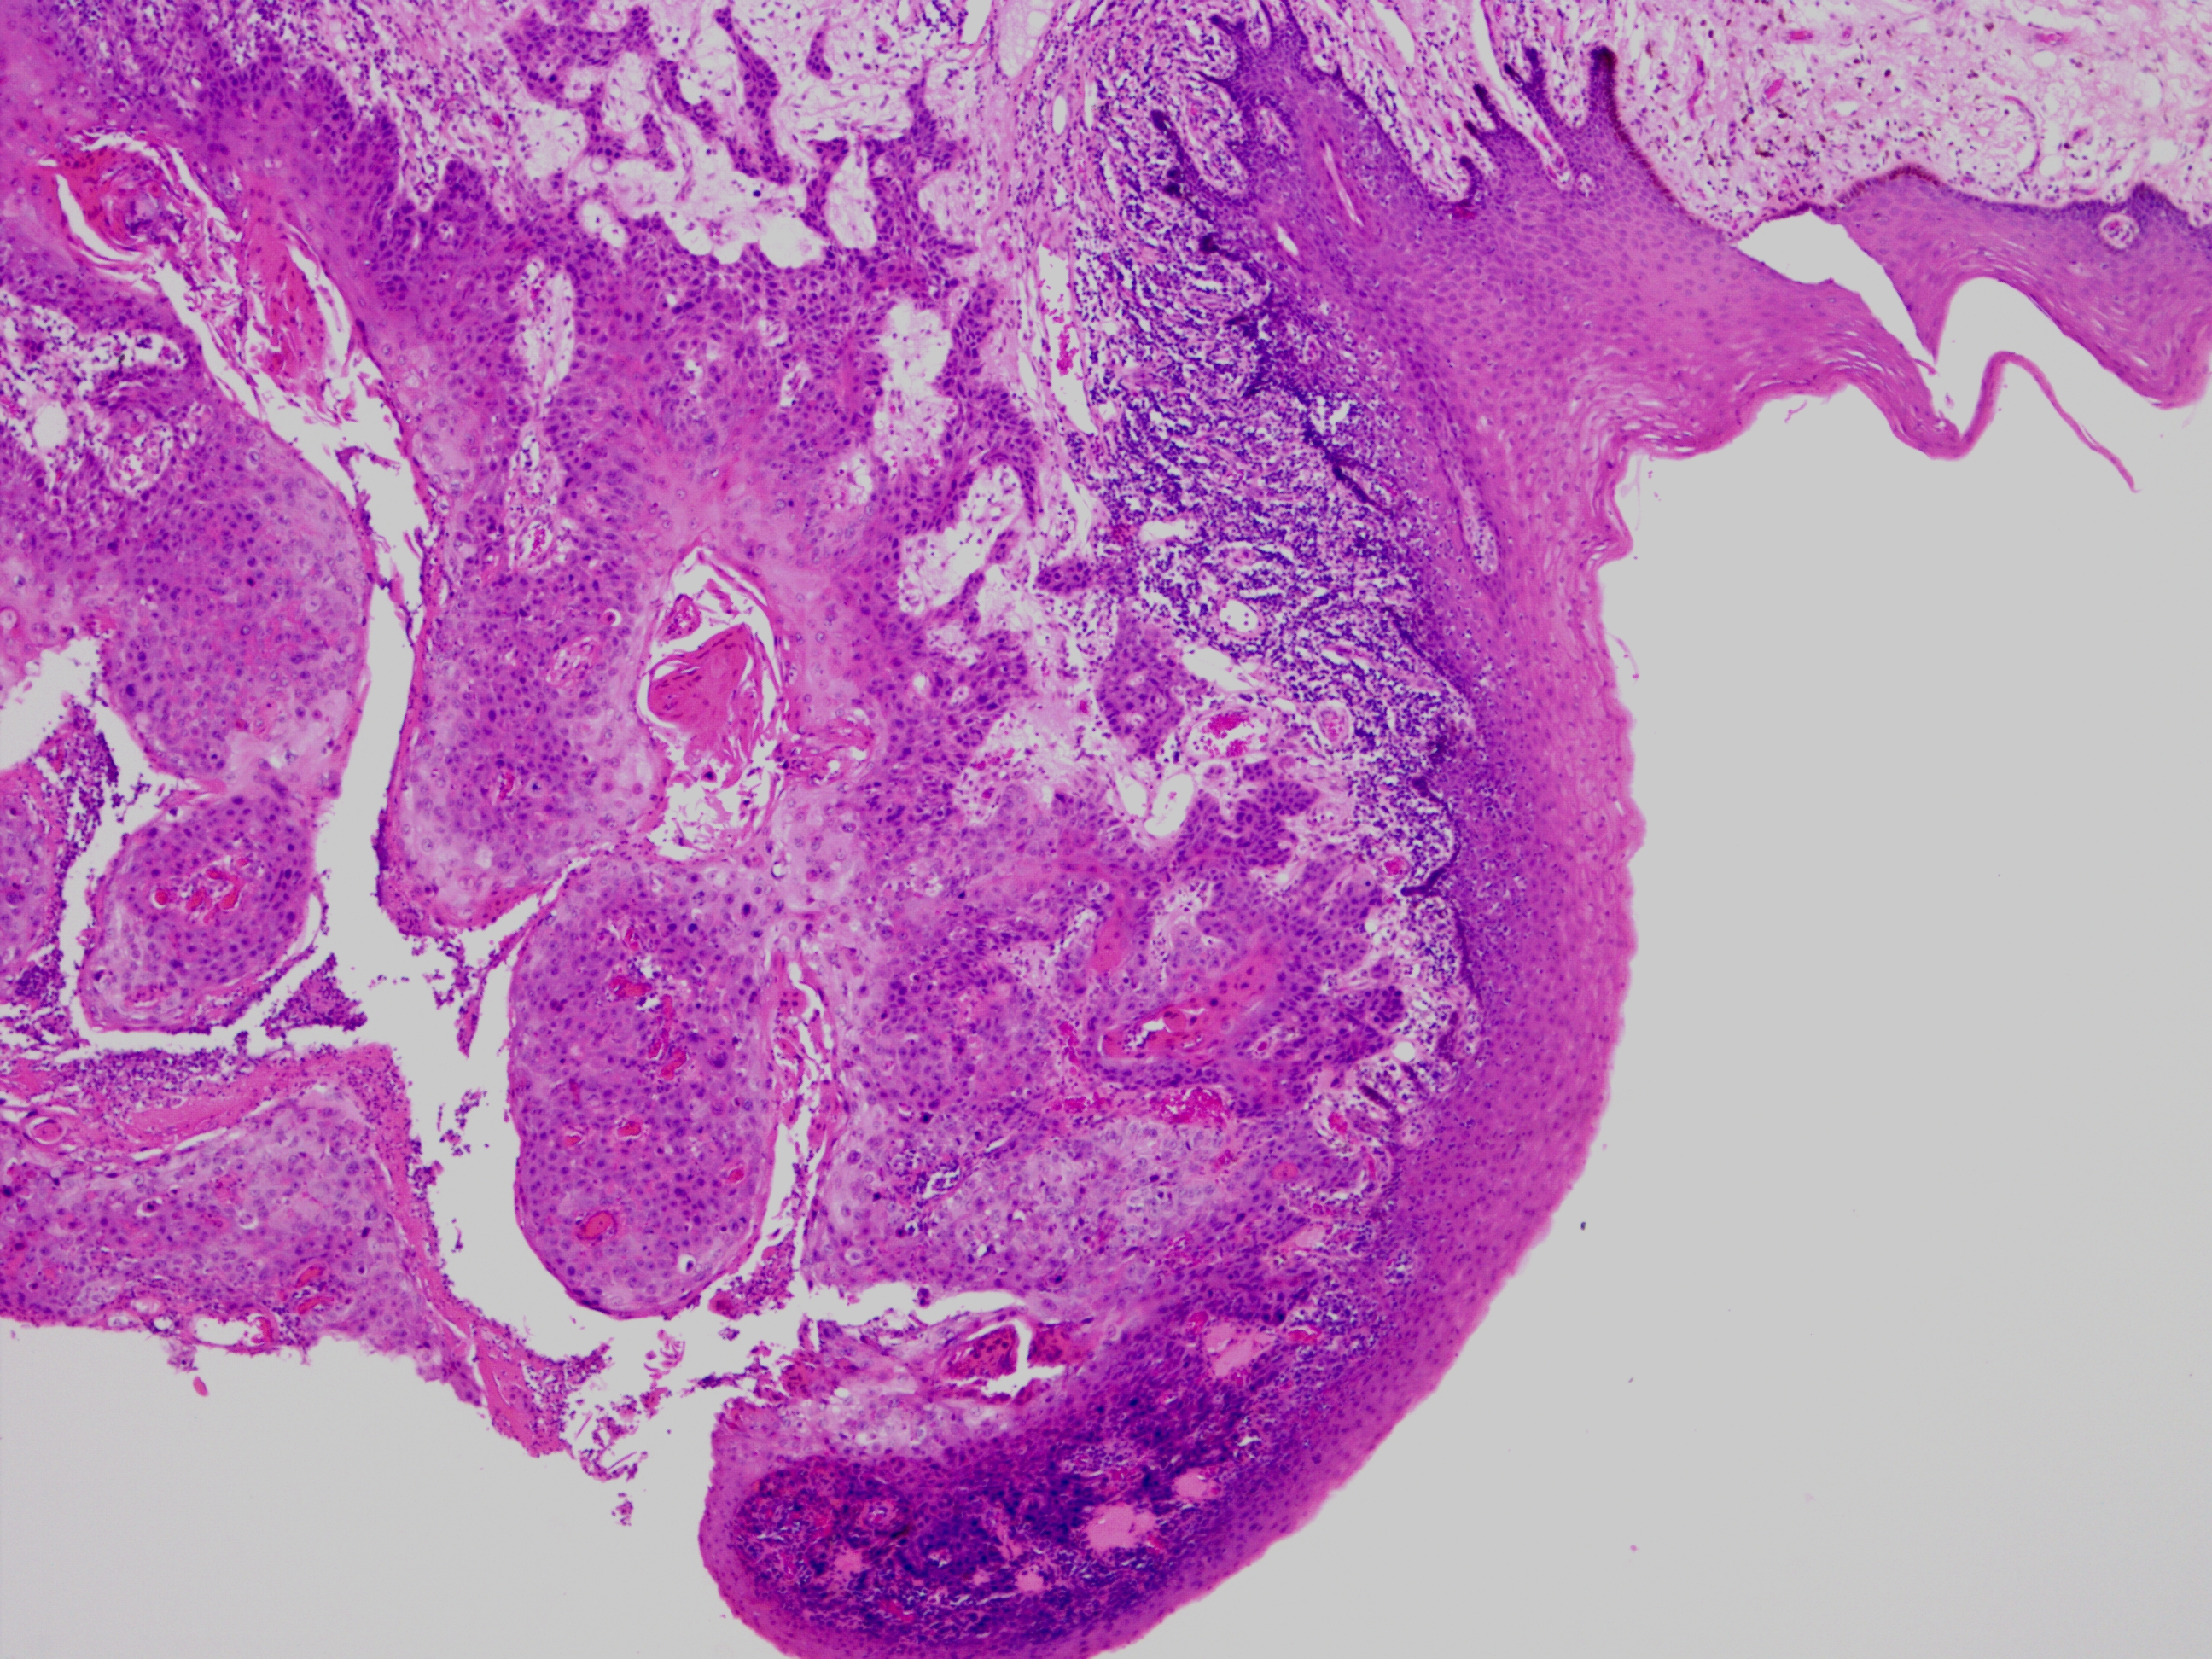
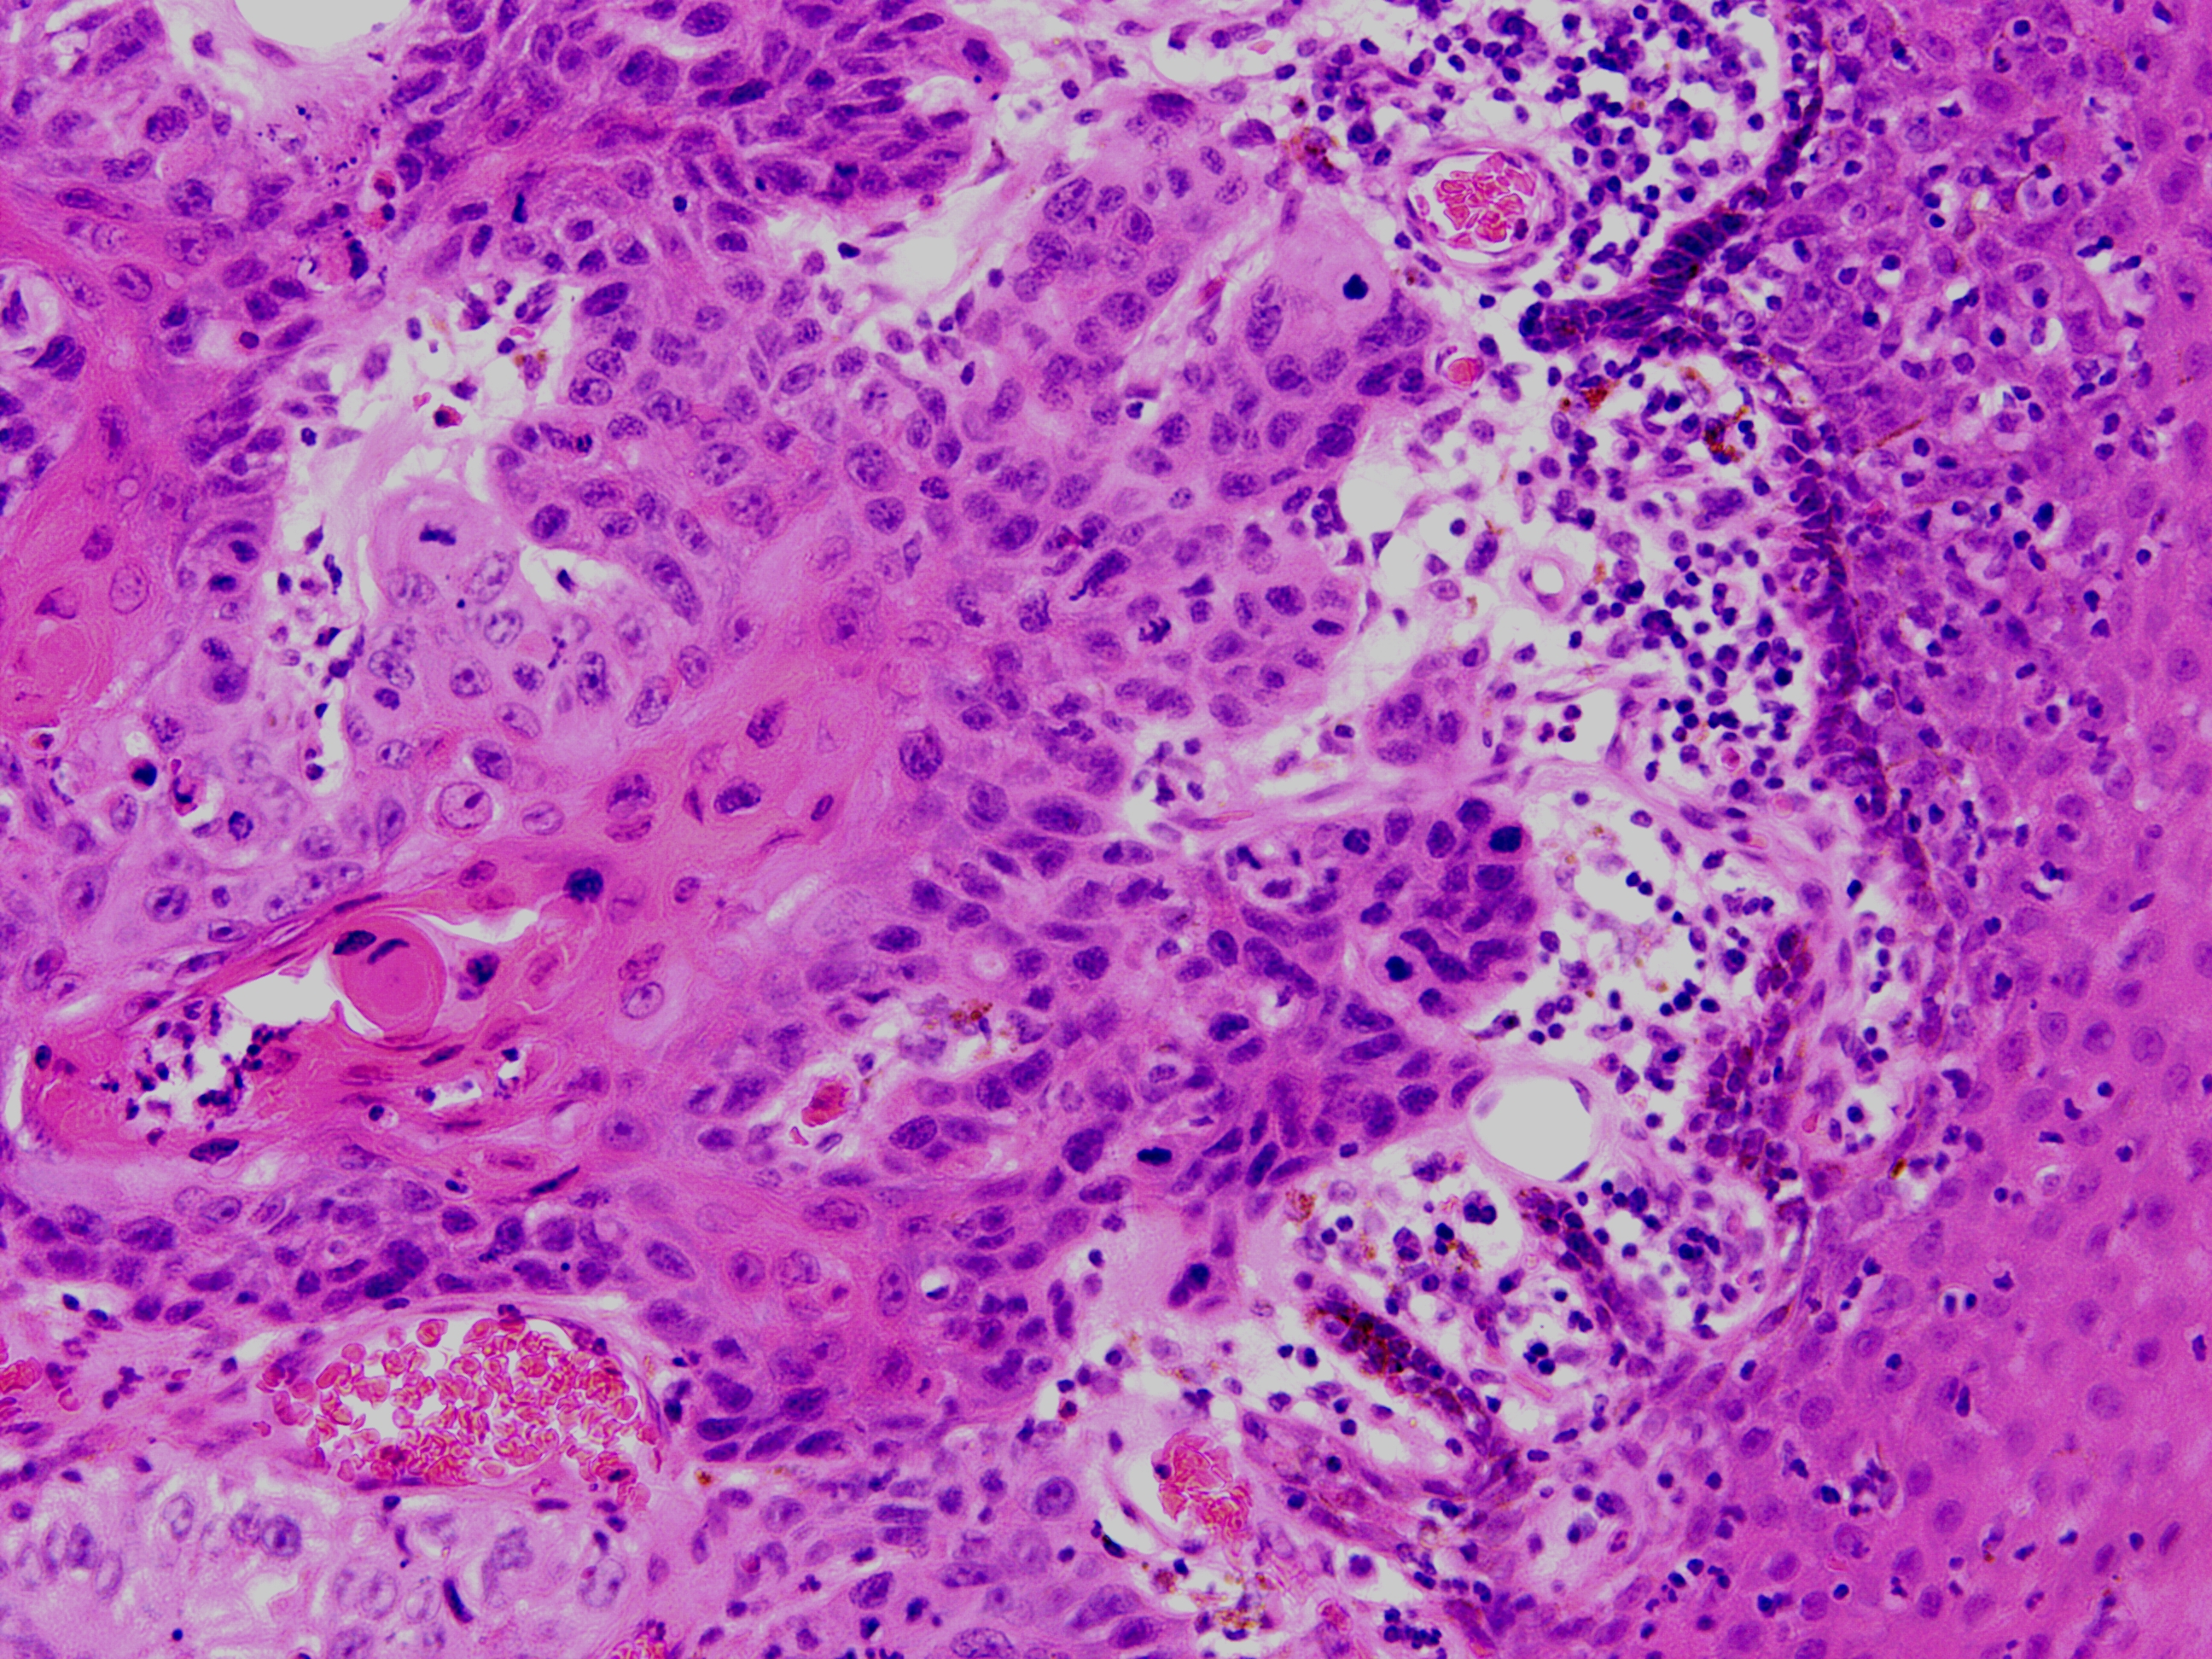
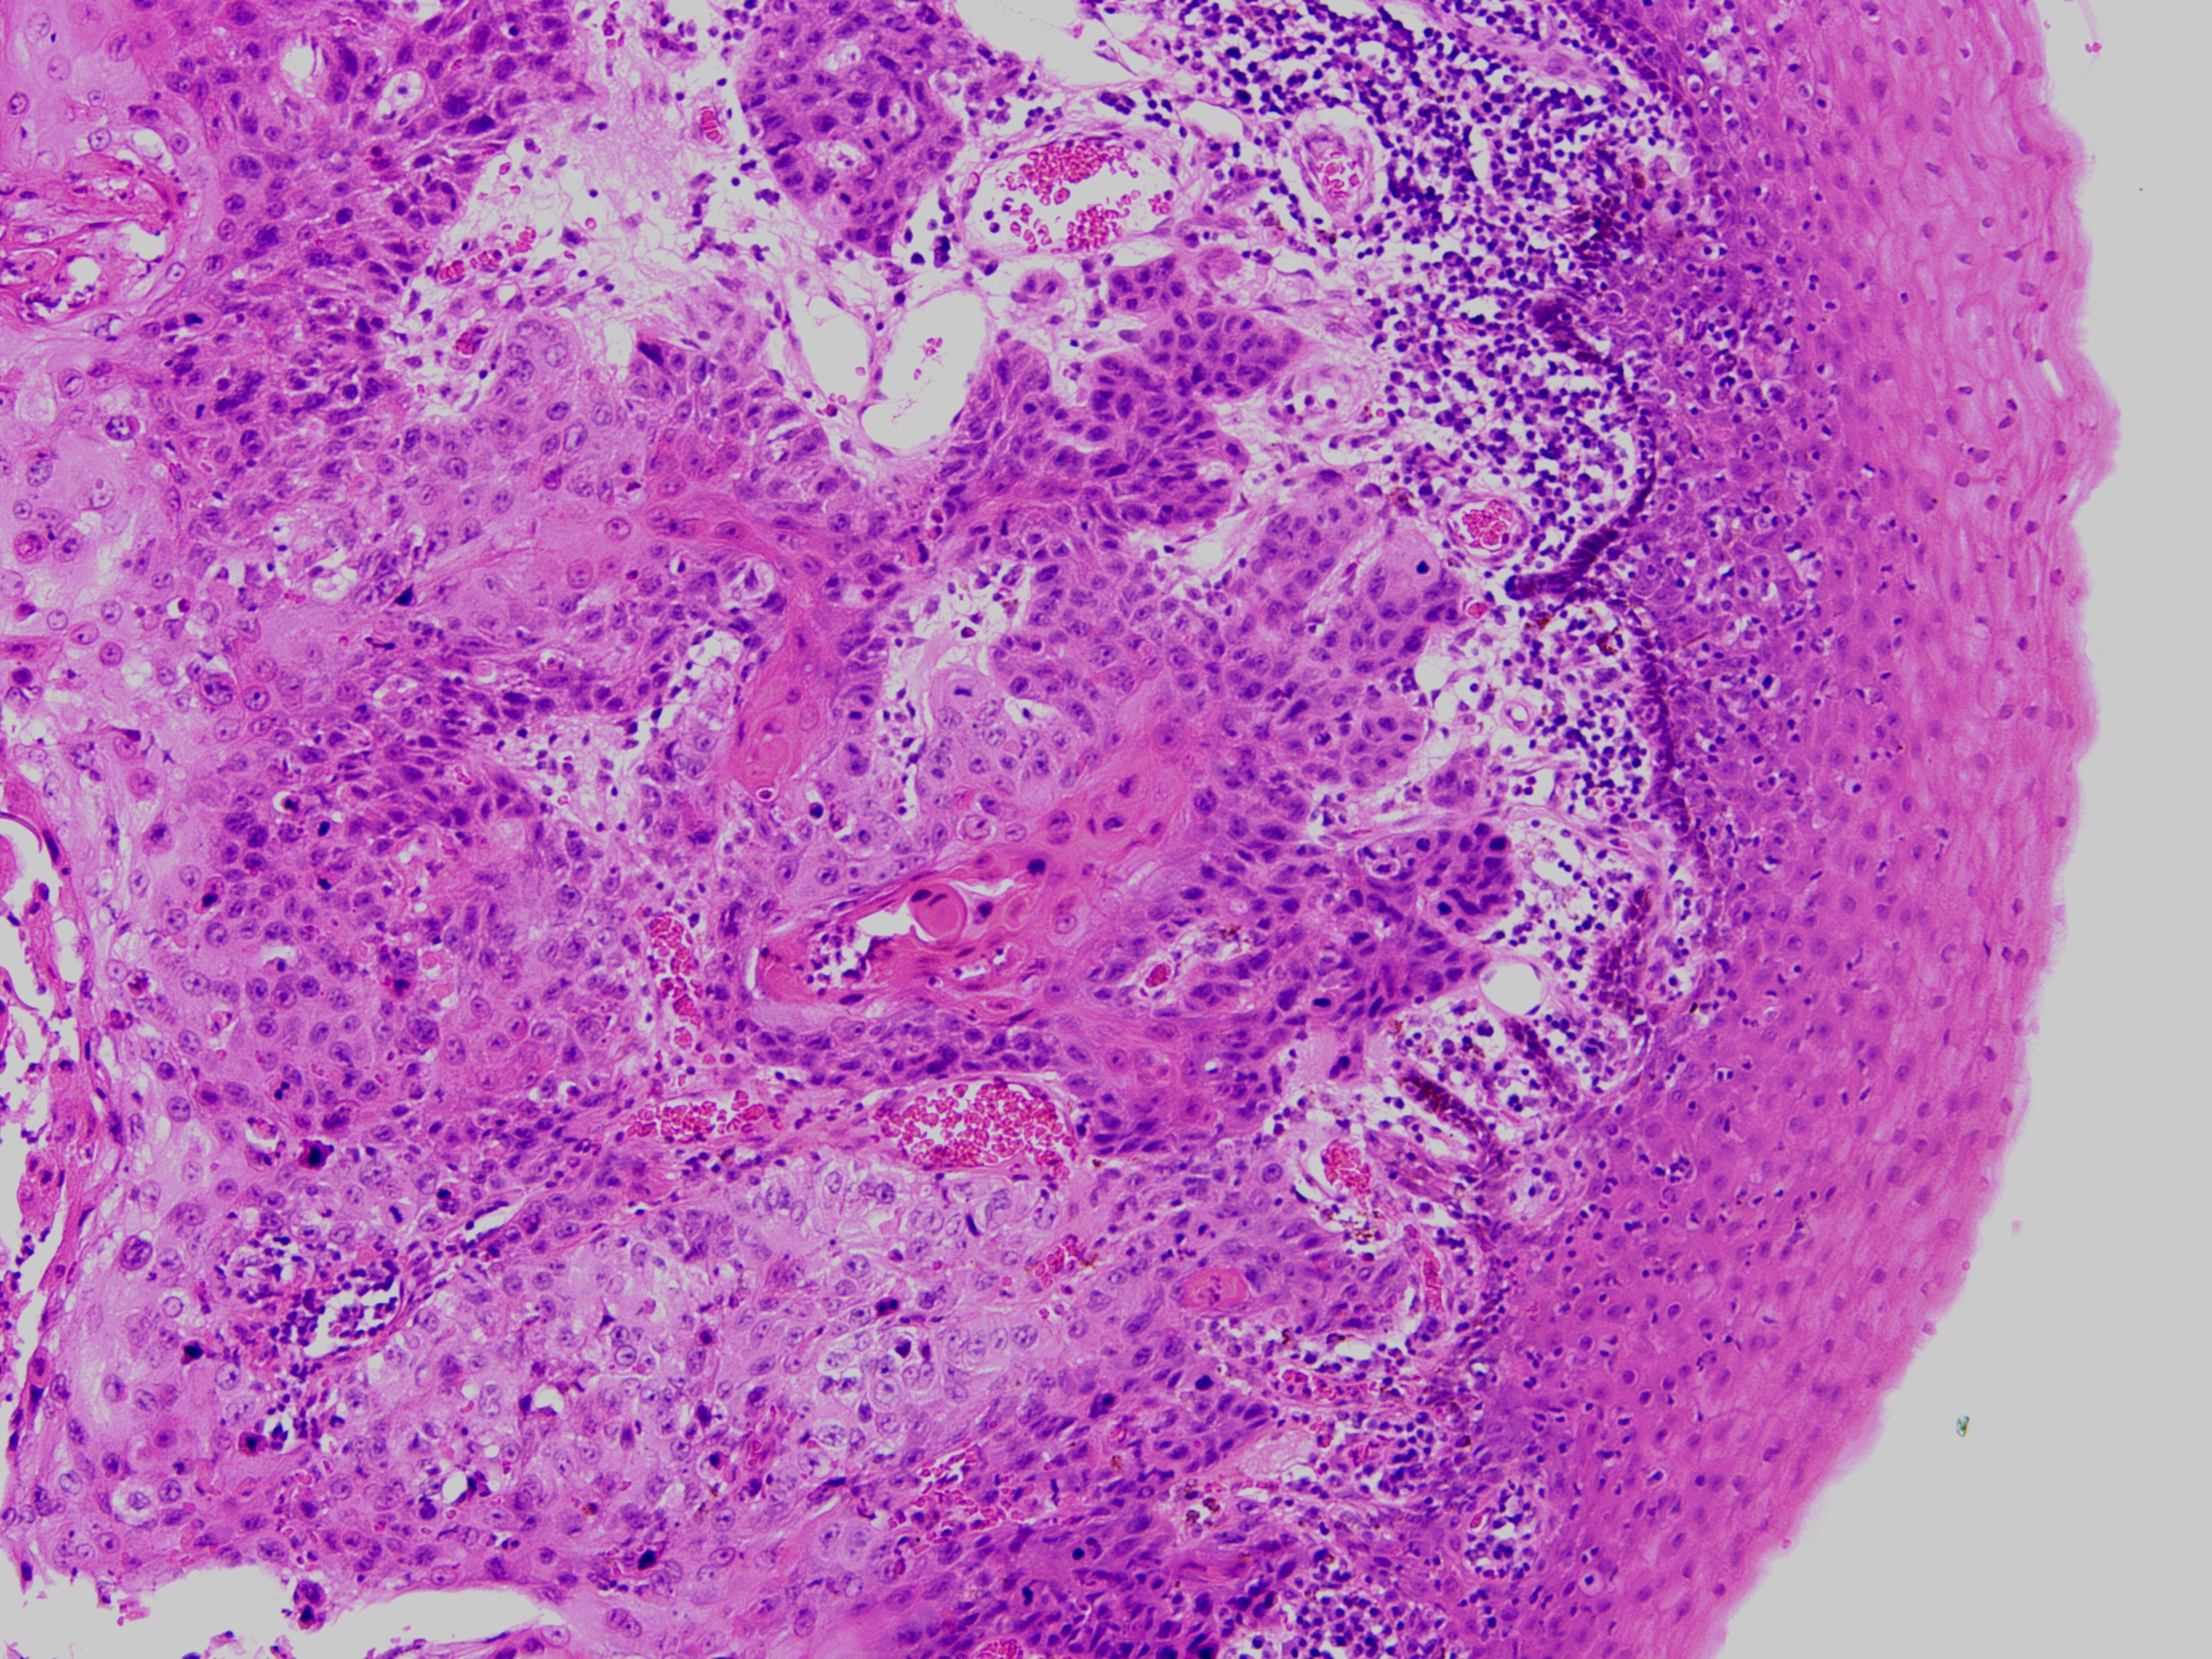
H&E section from the gingiva or jaw showing the lesion at ×40, ×200 and ×100, in that order.
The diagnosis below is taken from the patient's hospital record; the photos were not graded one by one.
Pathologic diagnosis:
Oral squamous cell carcinoma, moderately differentiated.